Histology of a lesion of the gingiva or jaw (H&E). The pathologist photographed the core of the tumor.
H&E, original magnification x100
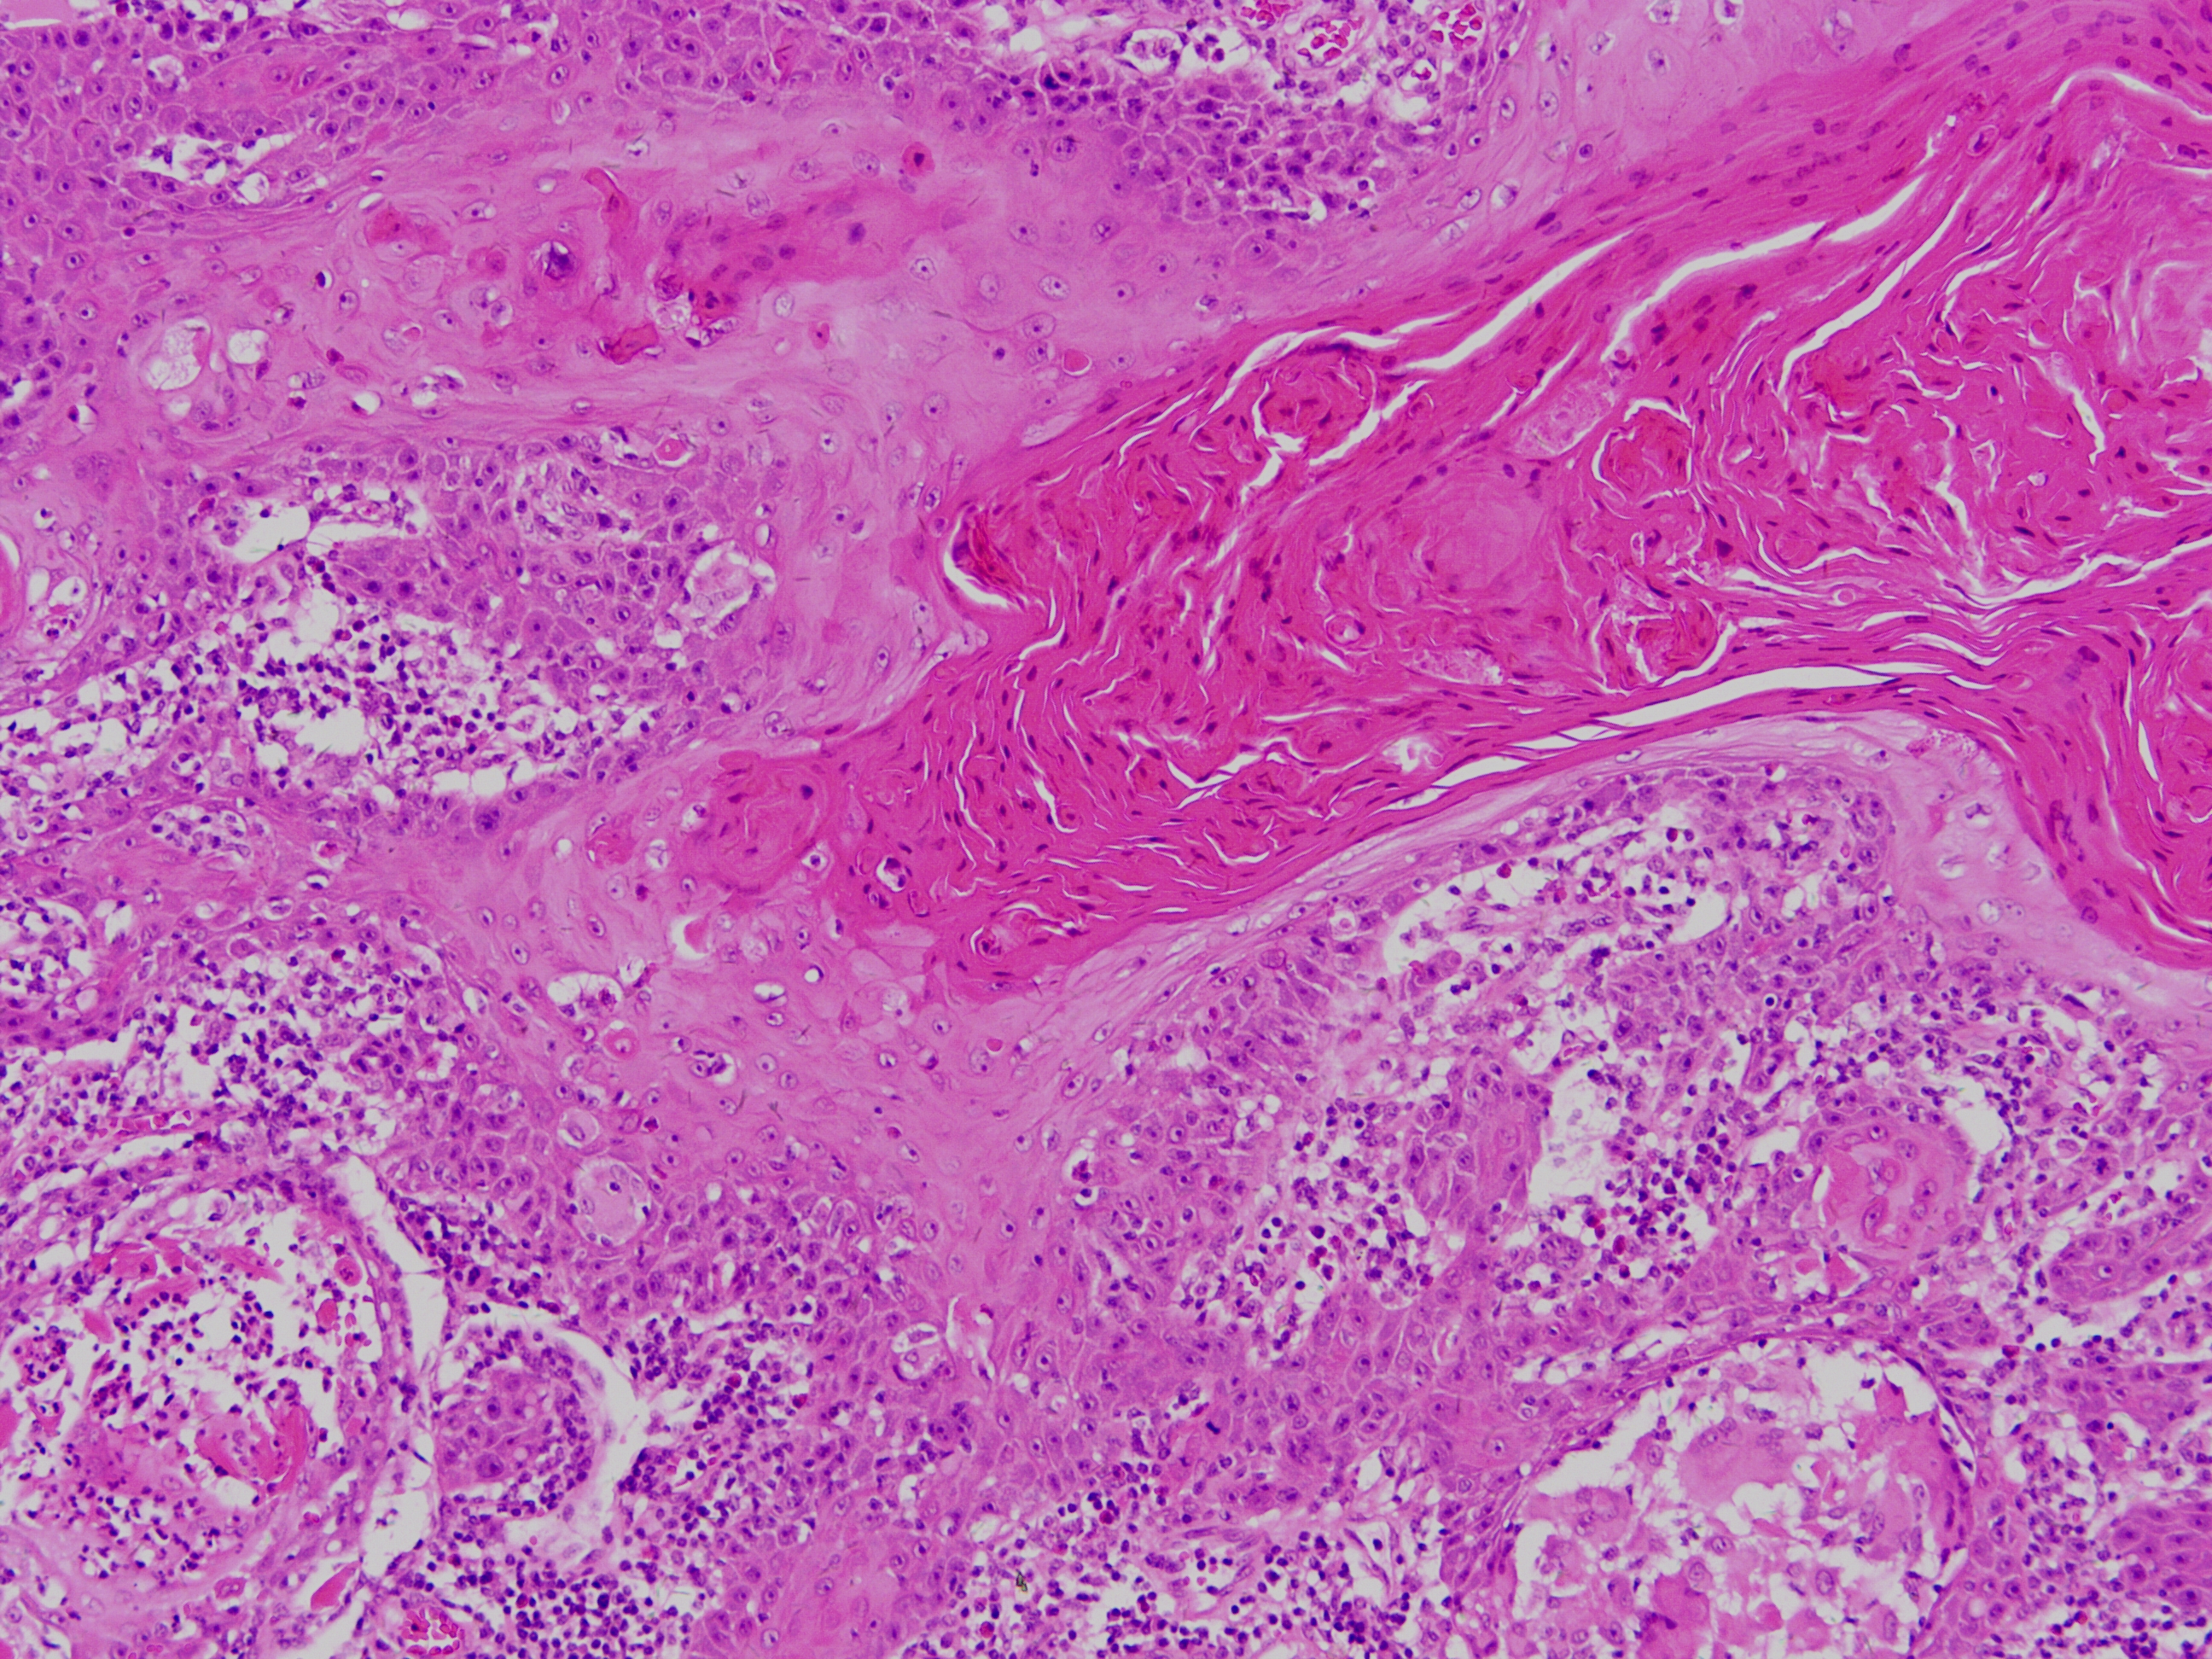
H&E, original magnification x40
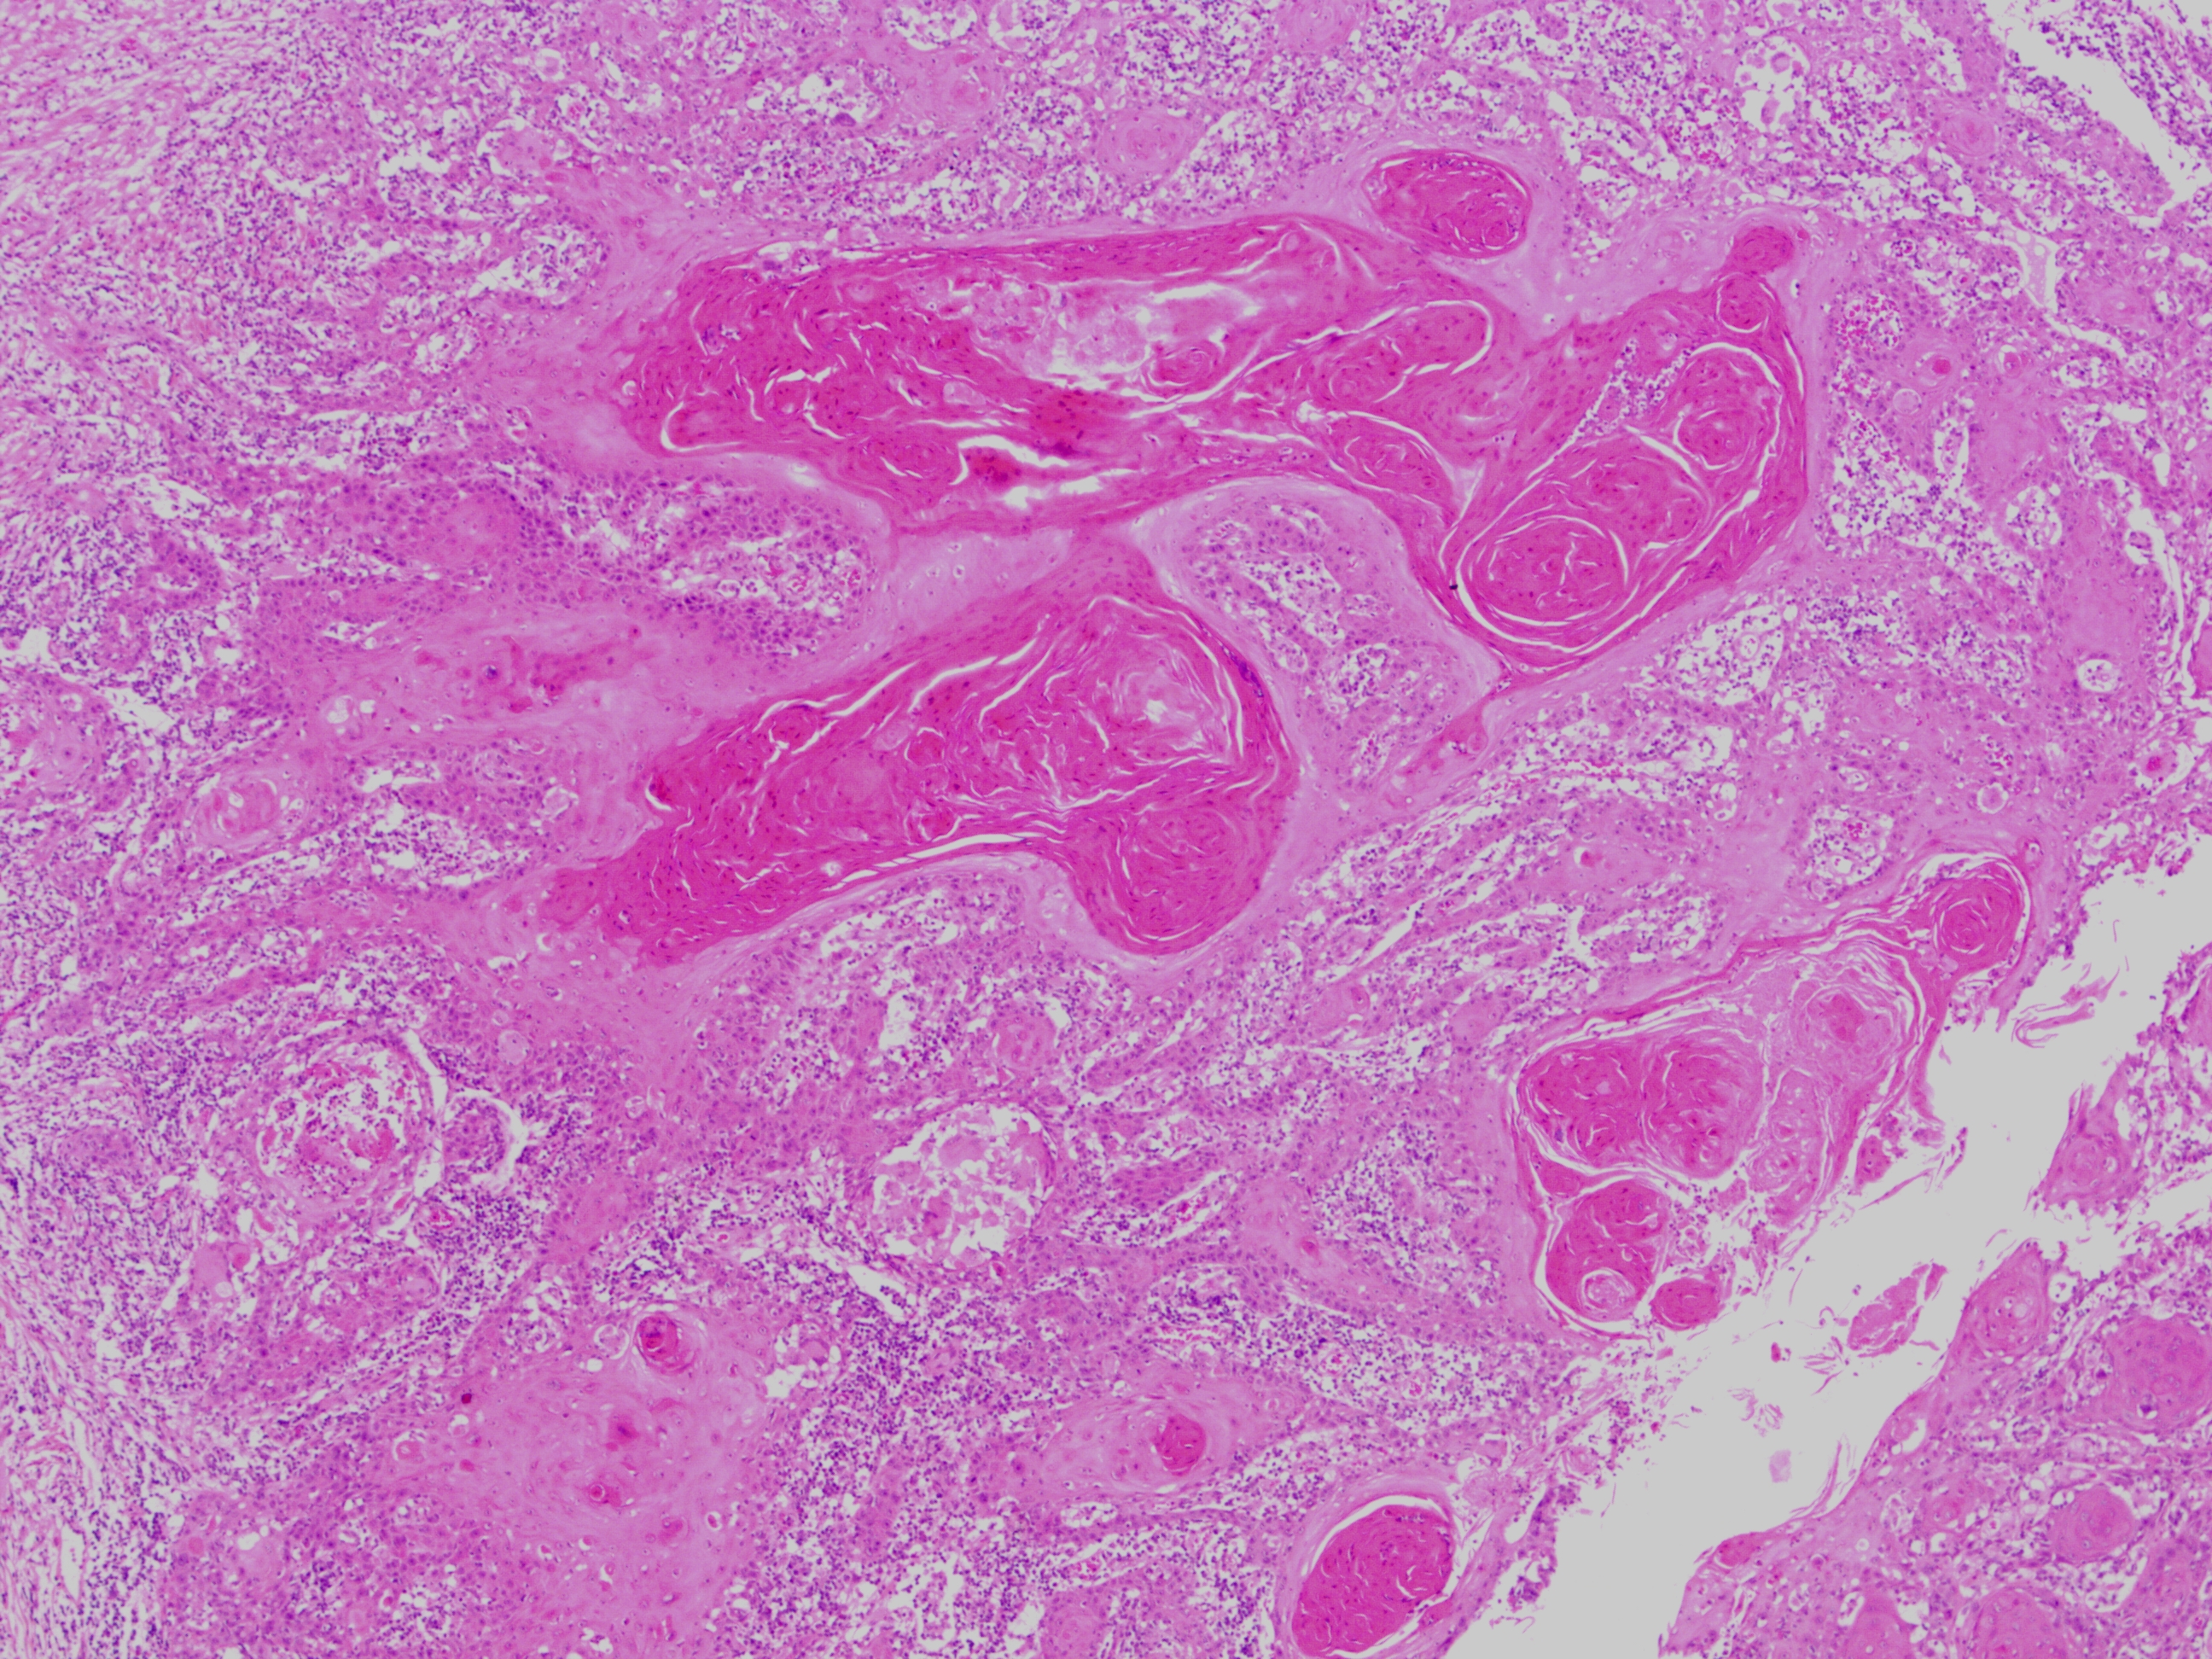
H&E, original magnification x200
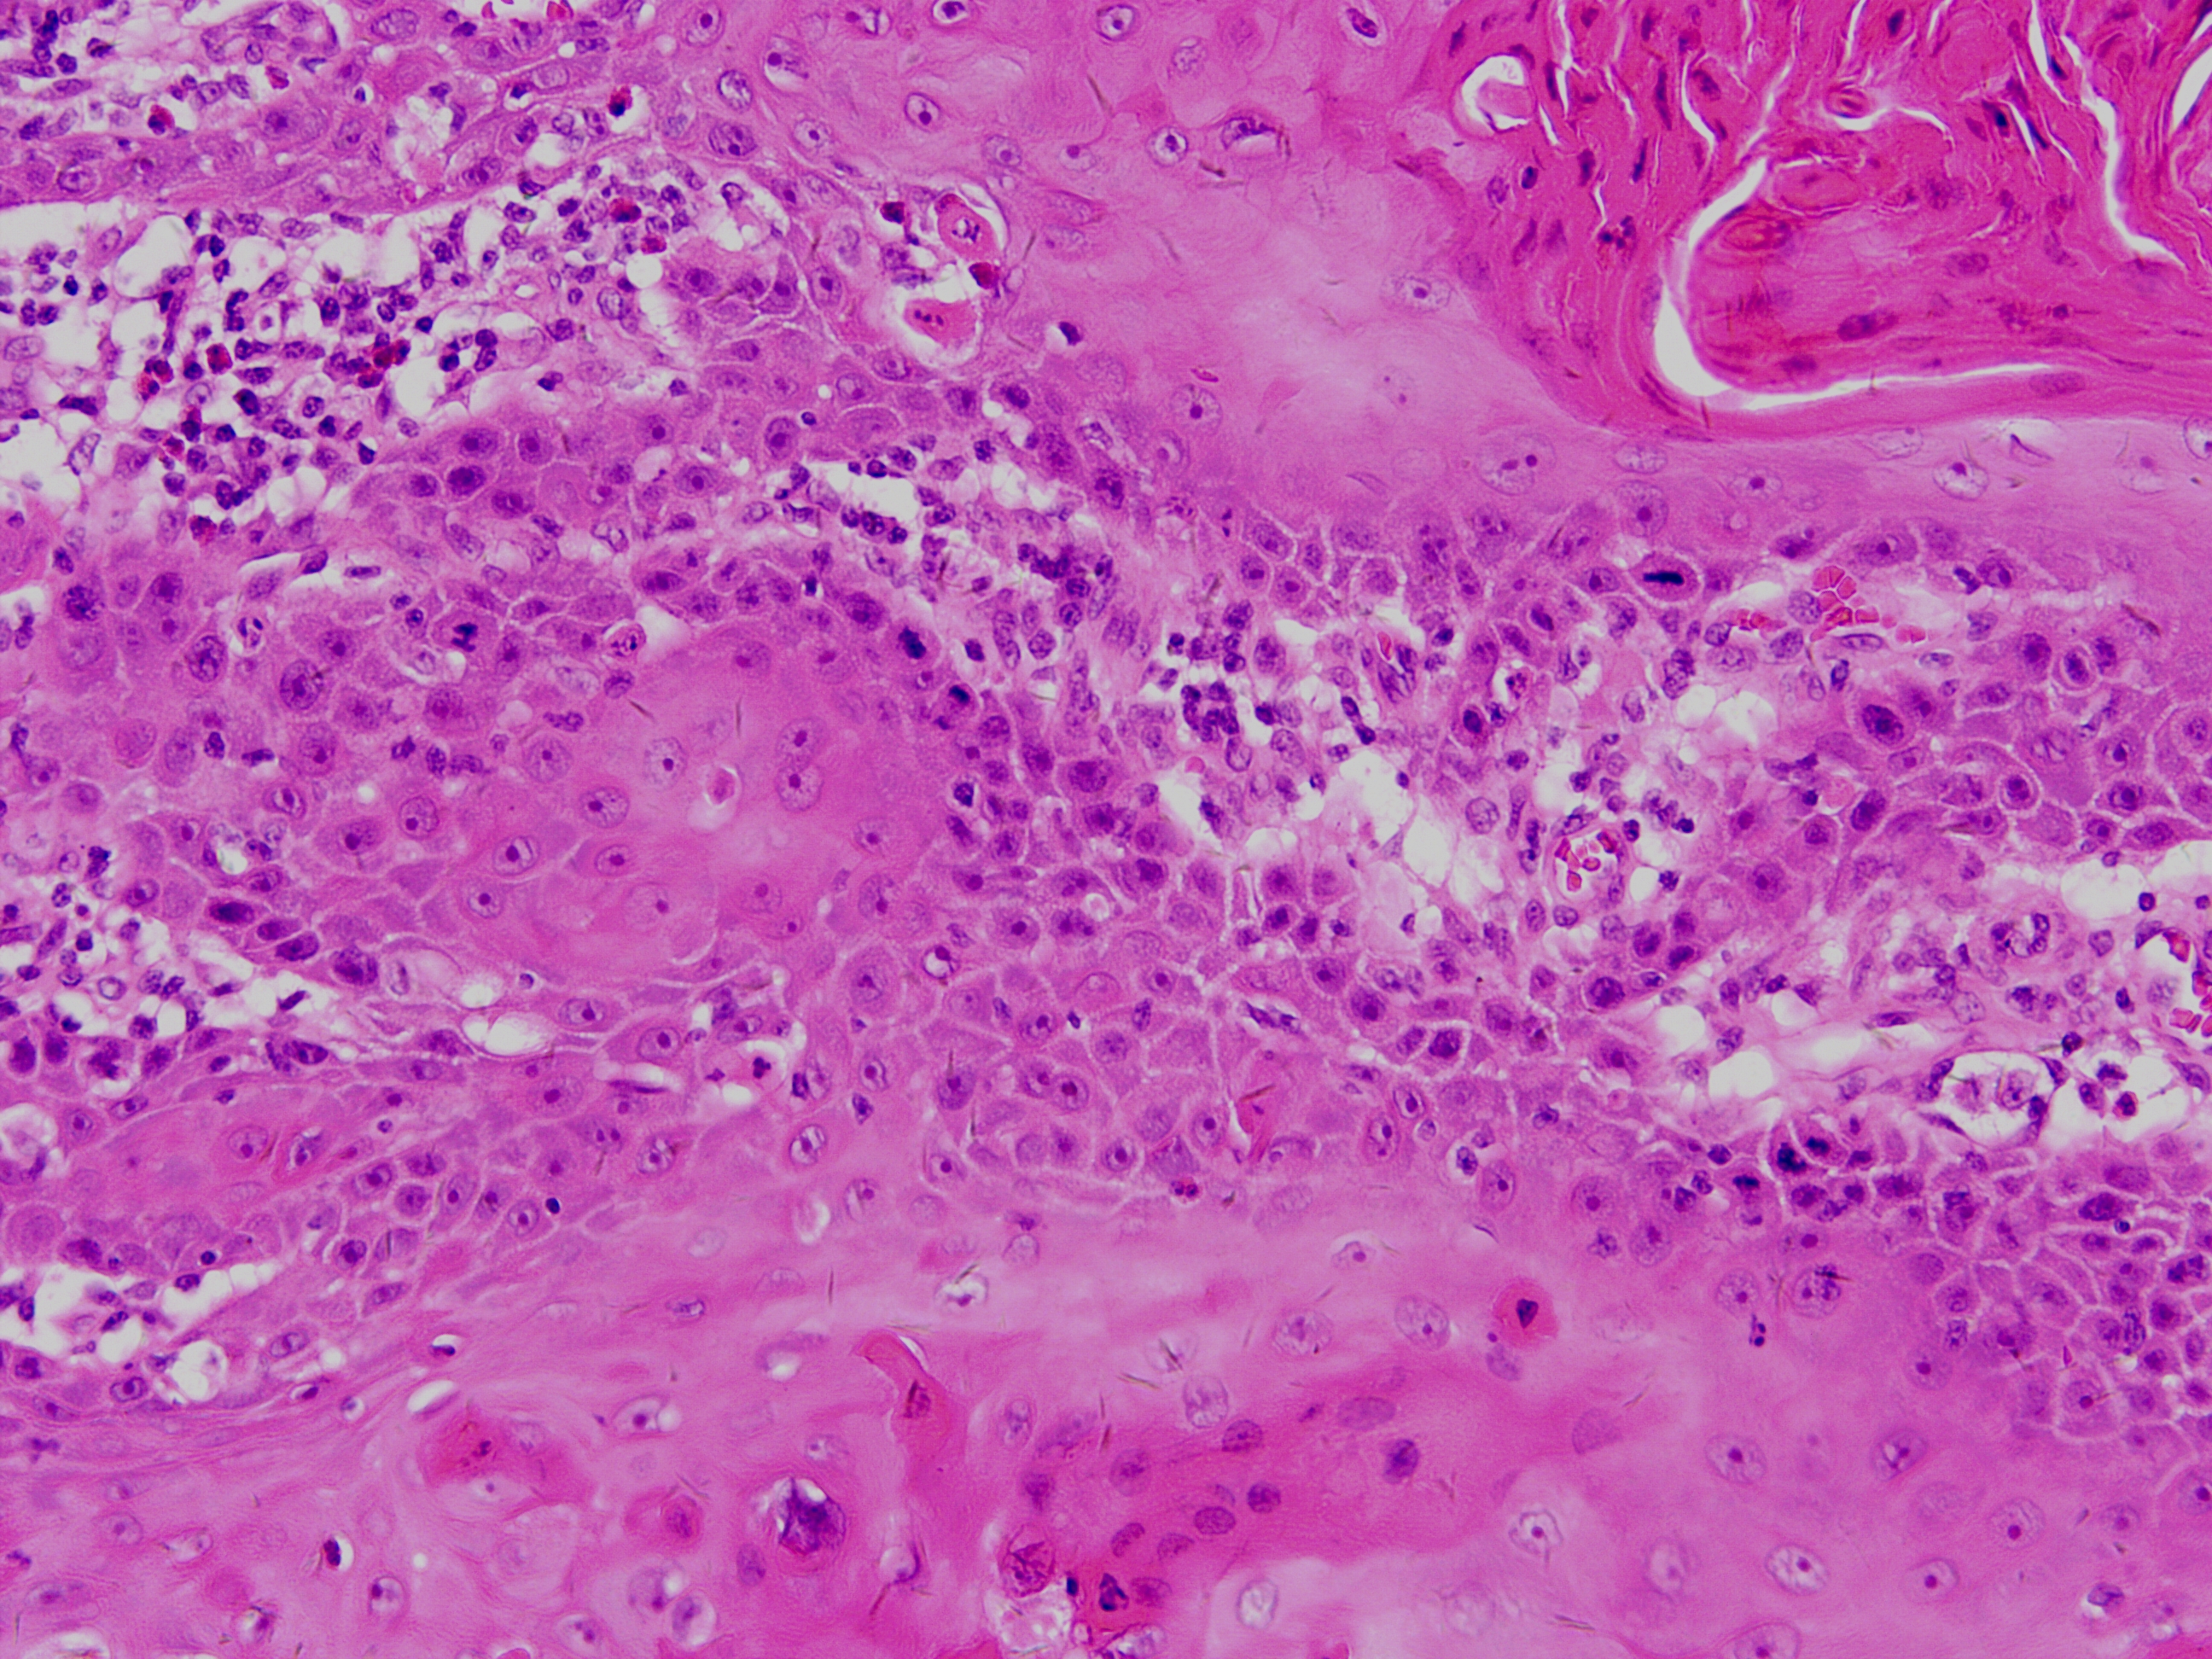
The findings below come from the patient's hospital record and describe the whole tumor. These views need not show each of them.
The recorded diagnosis is moderately differentiated oral squamous cell carcinoma. No evidence of perineural invasion (PNI), vascular invasion or regional lymph node metastasis is recorded. The surgical margin was recorded as negative.